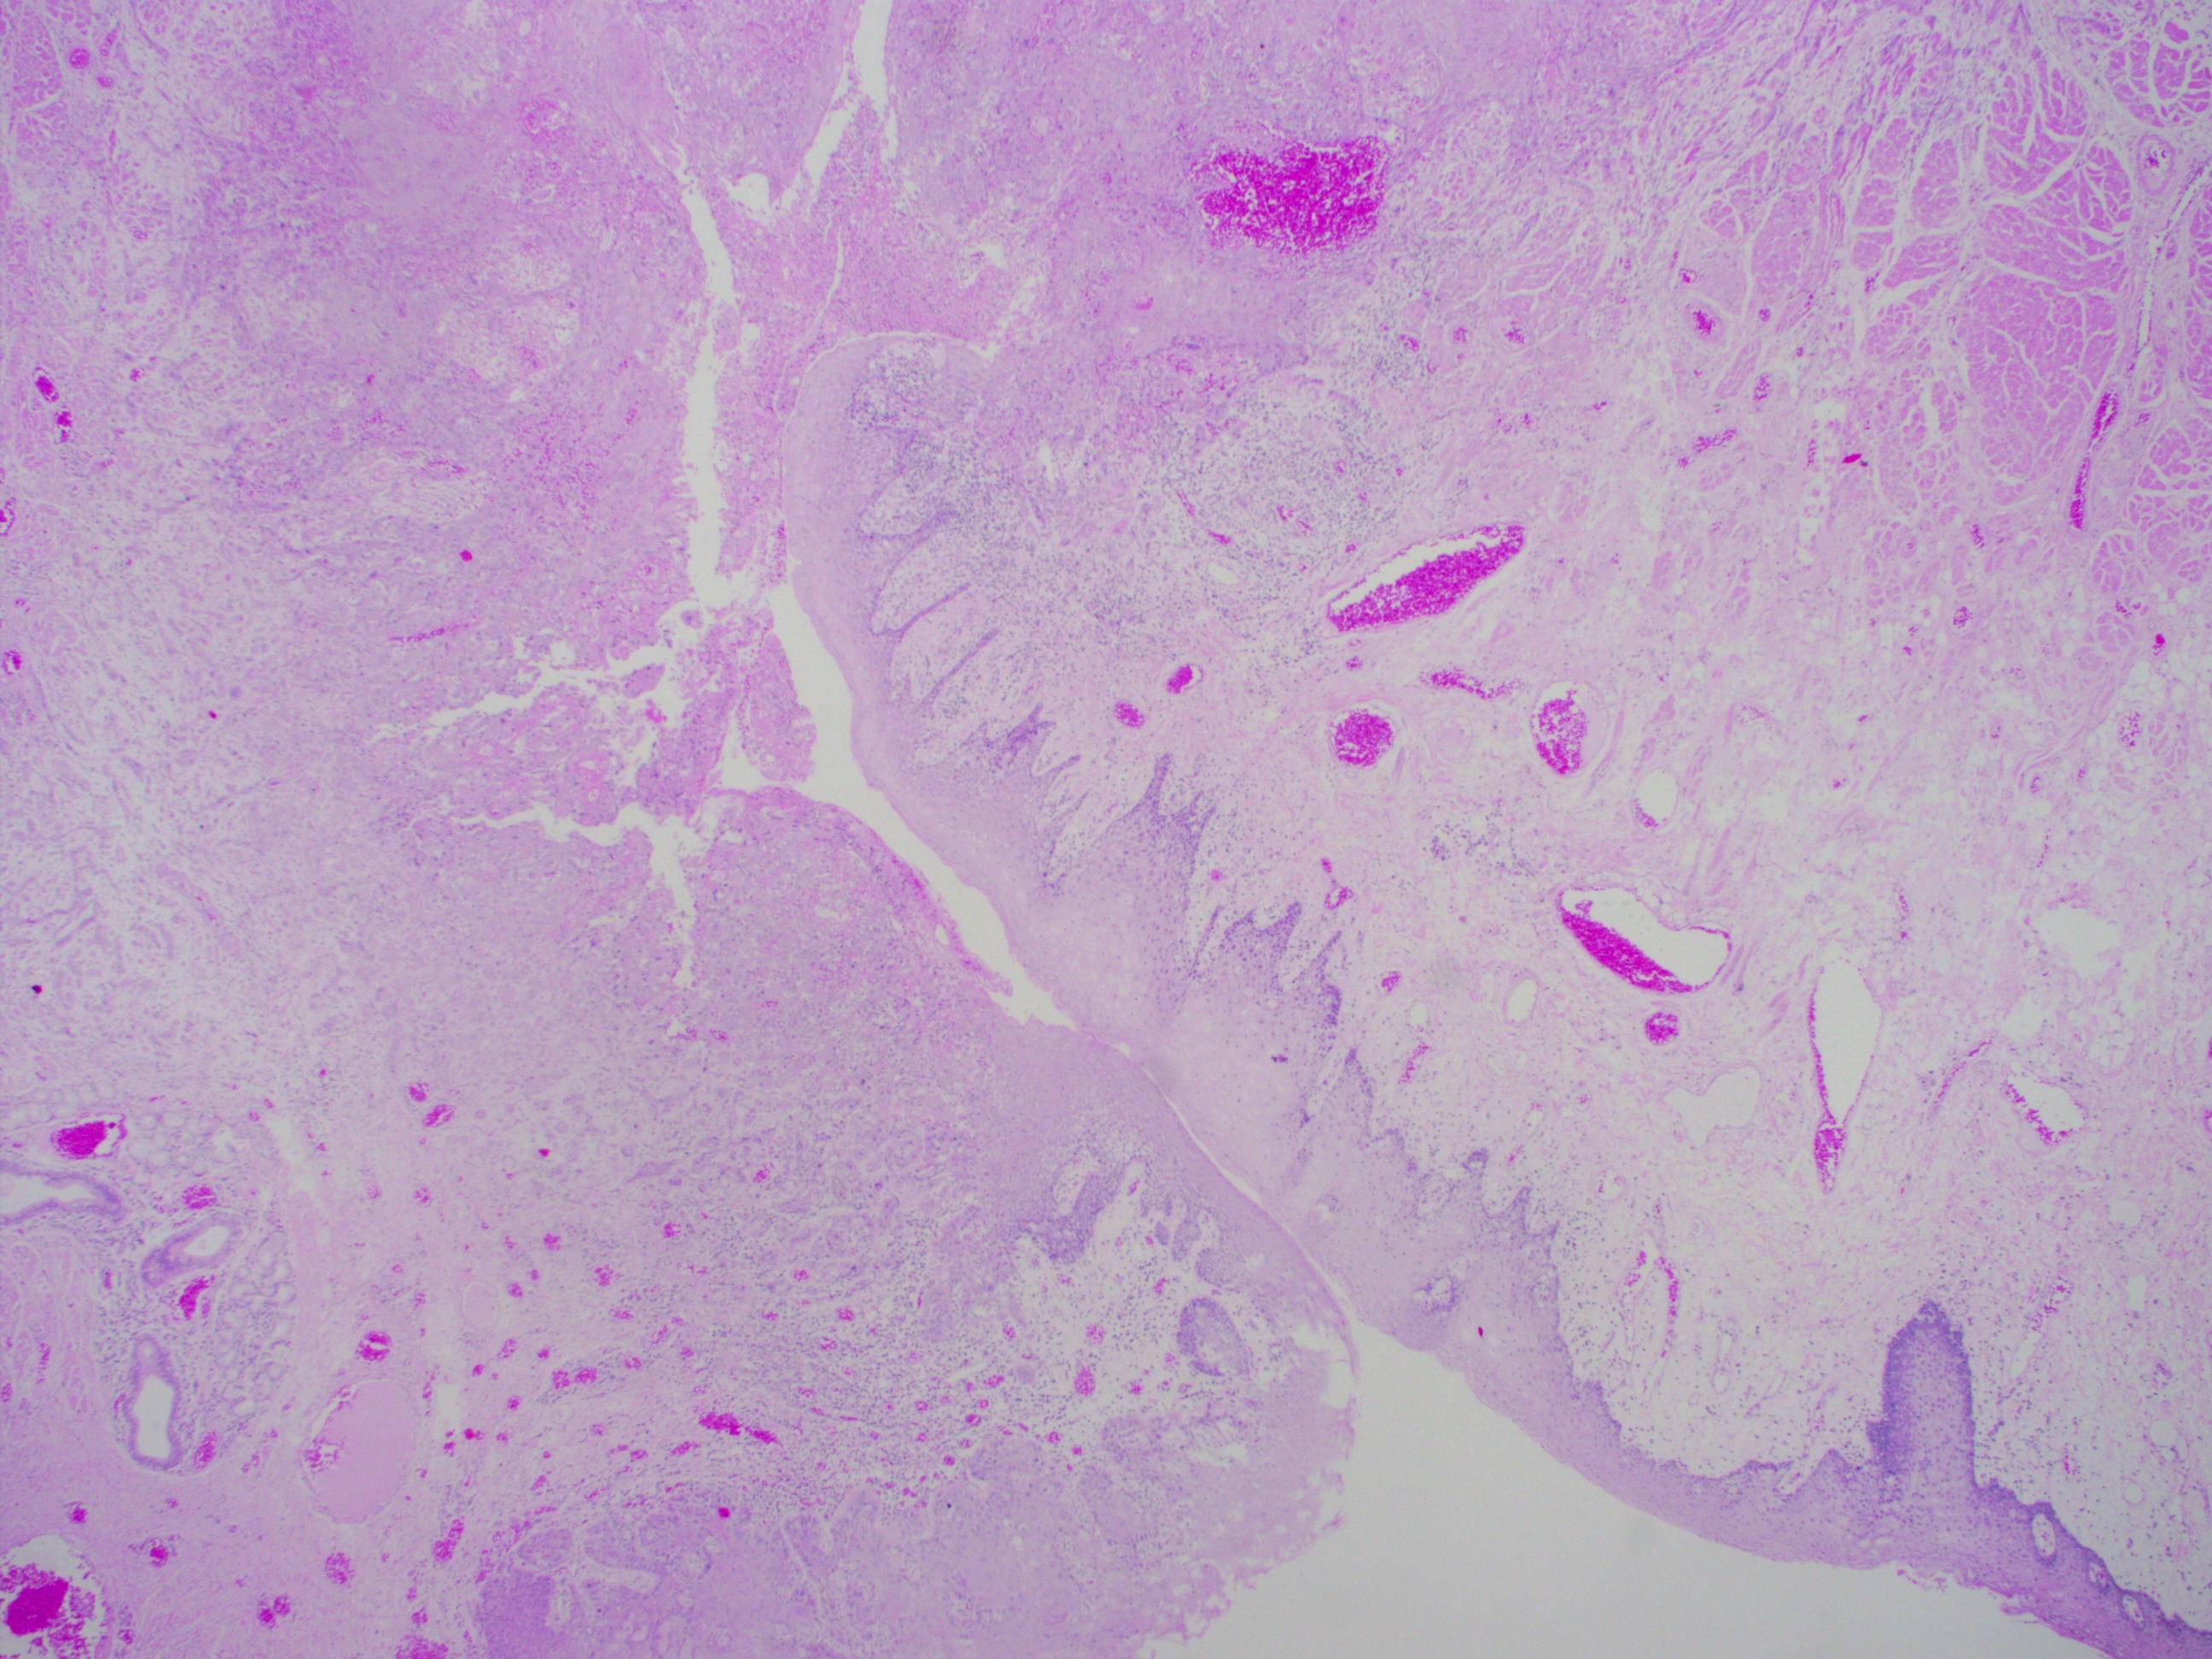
Above: total magnification 20×.
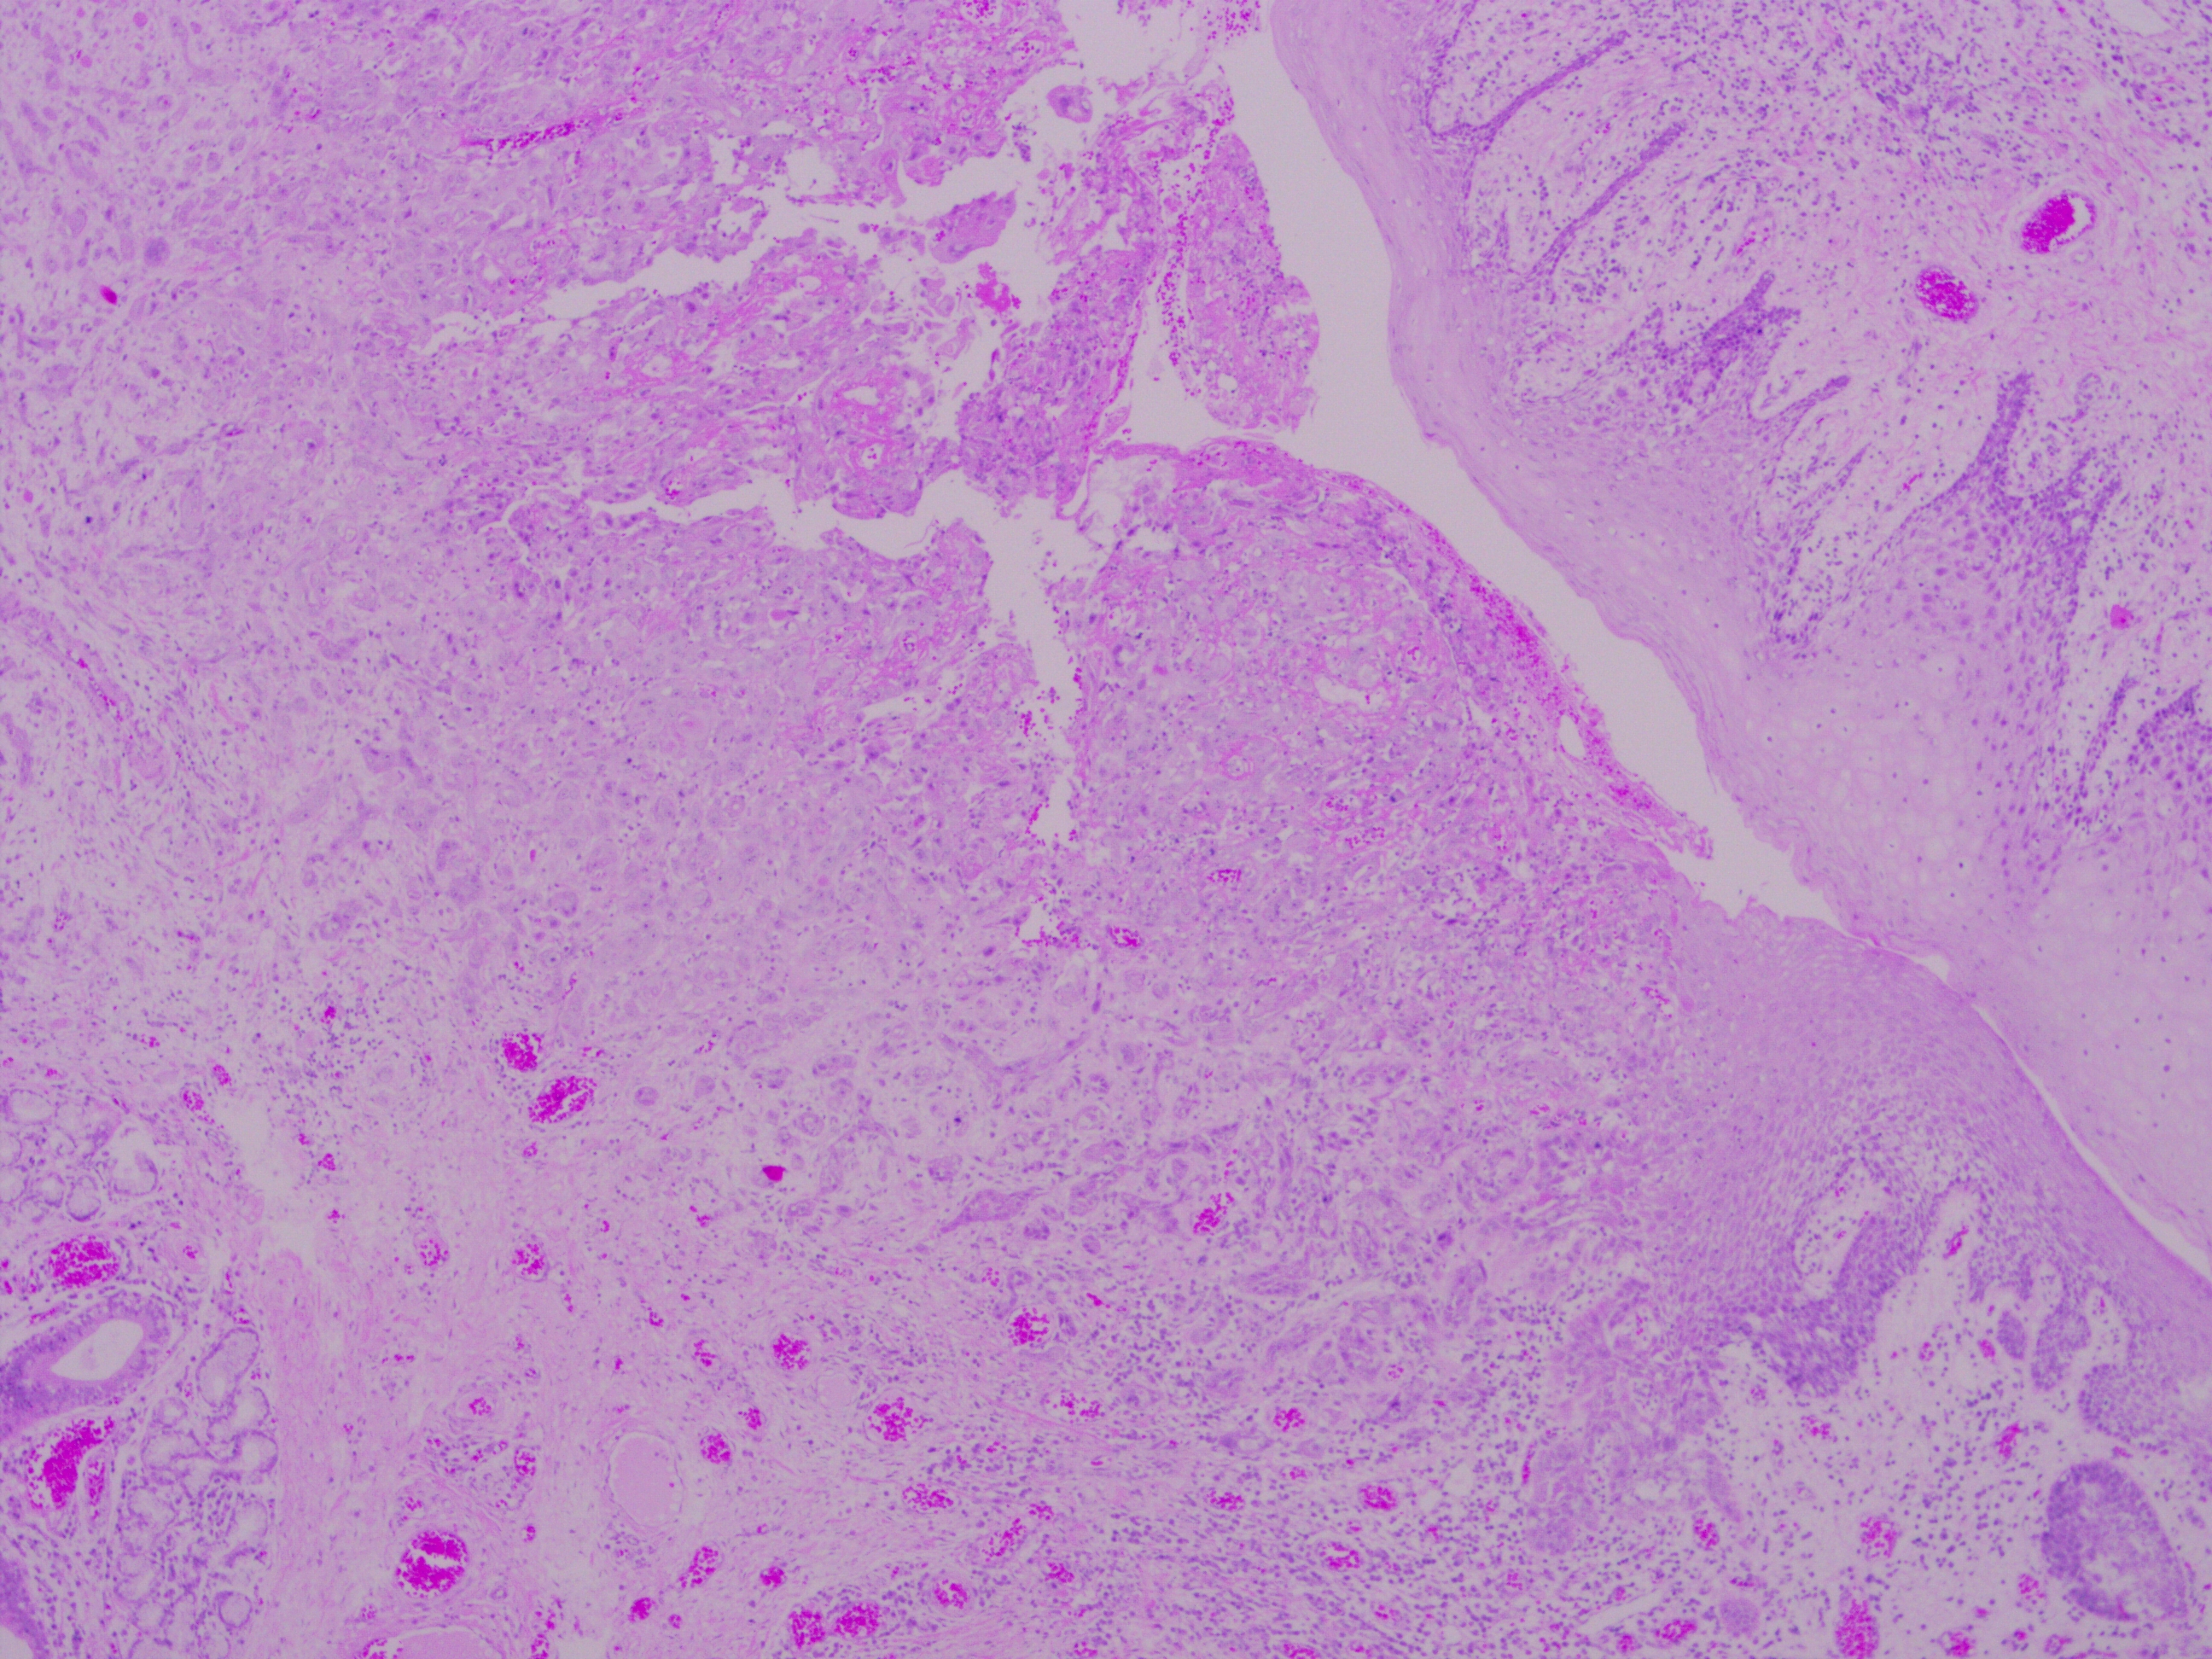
Above: total magnification 40×.
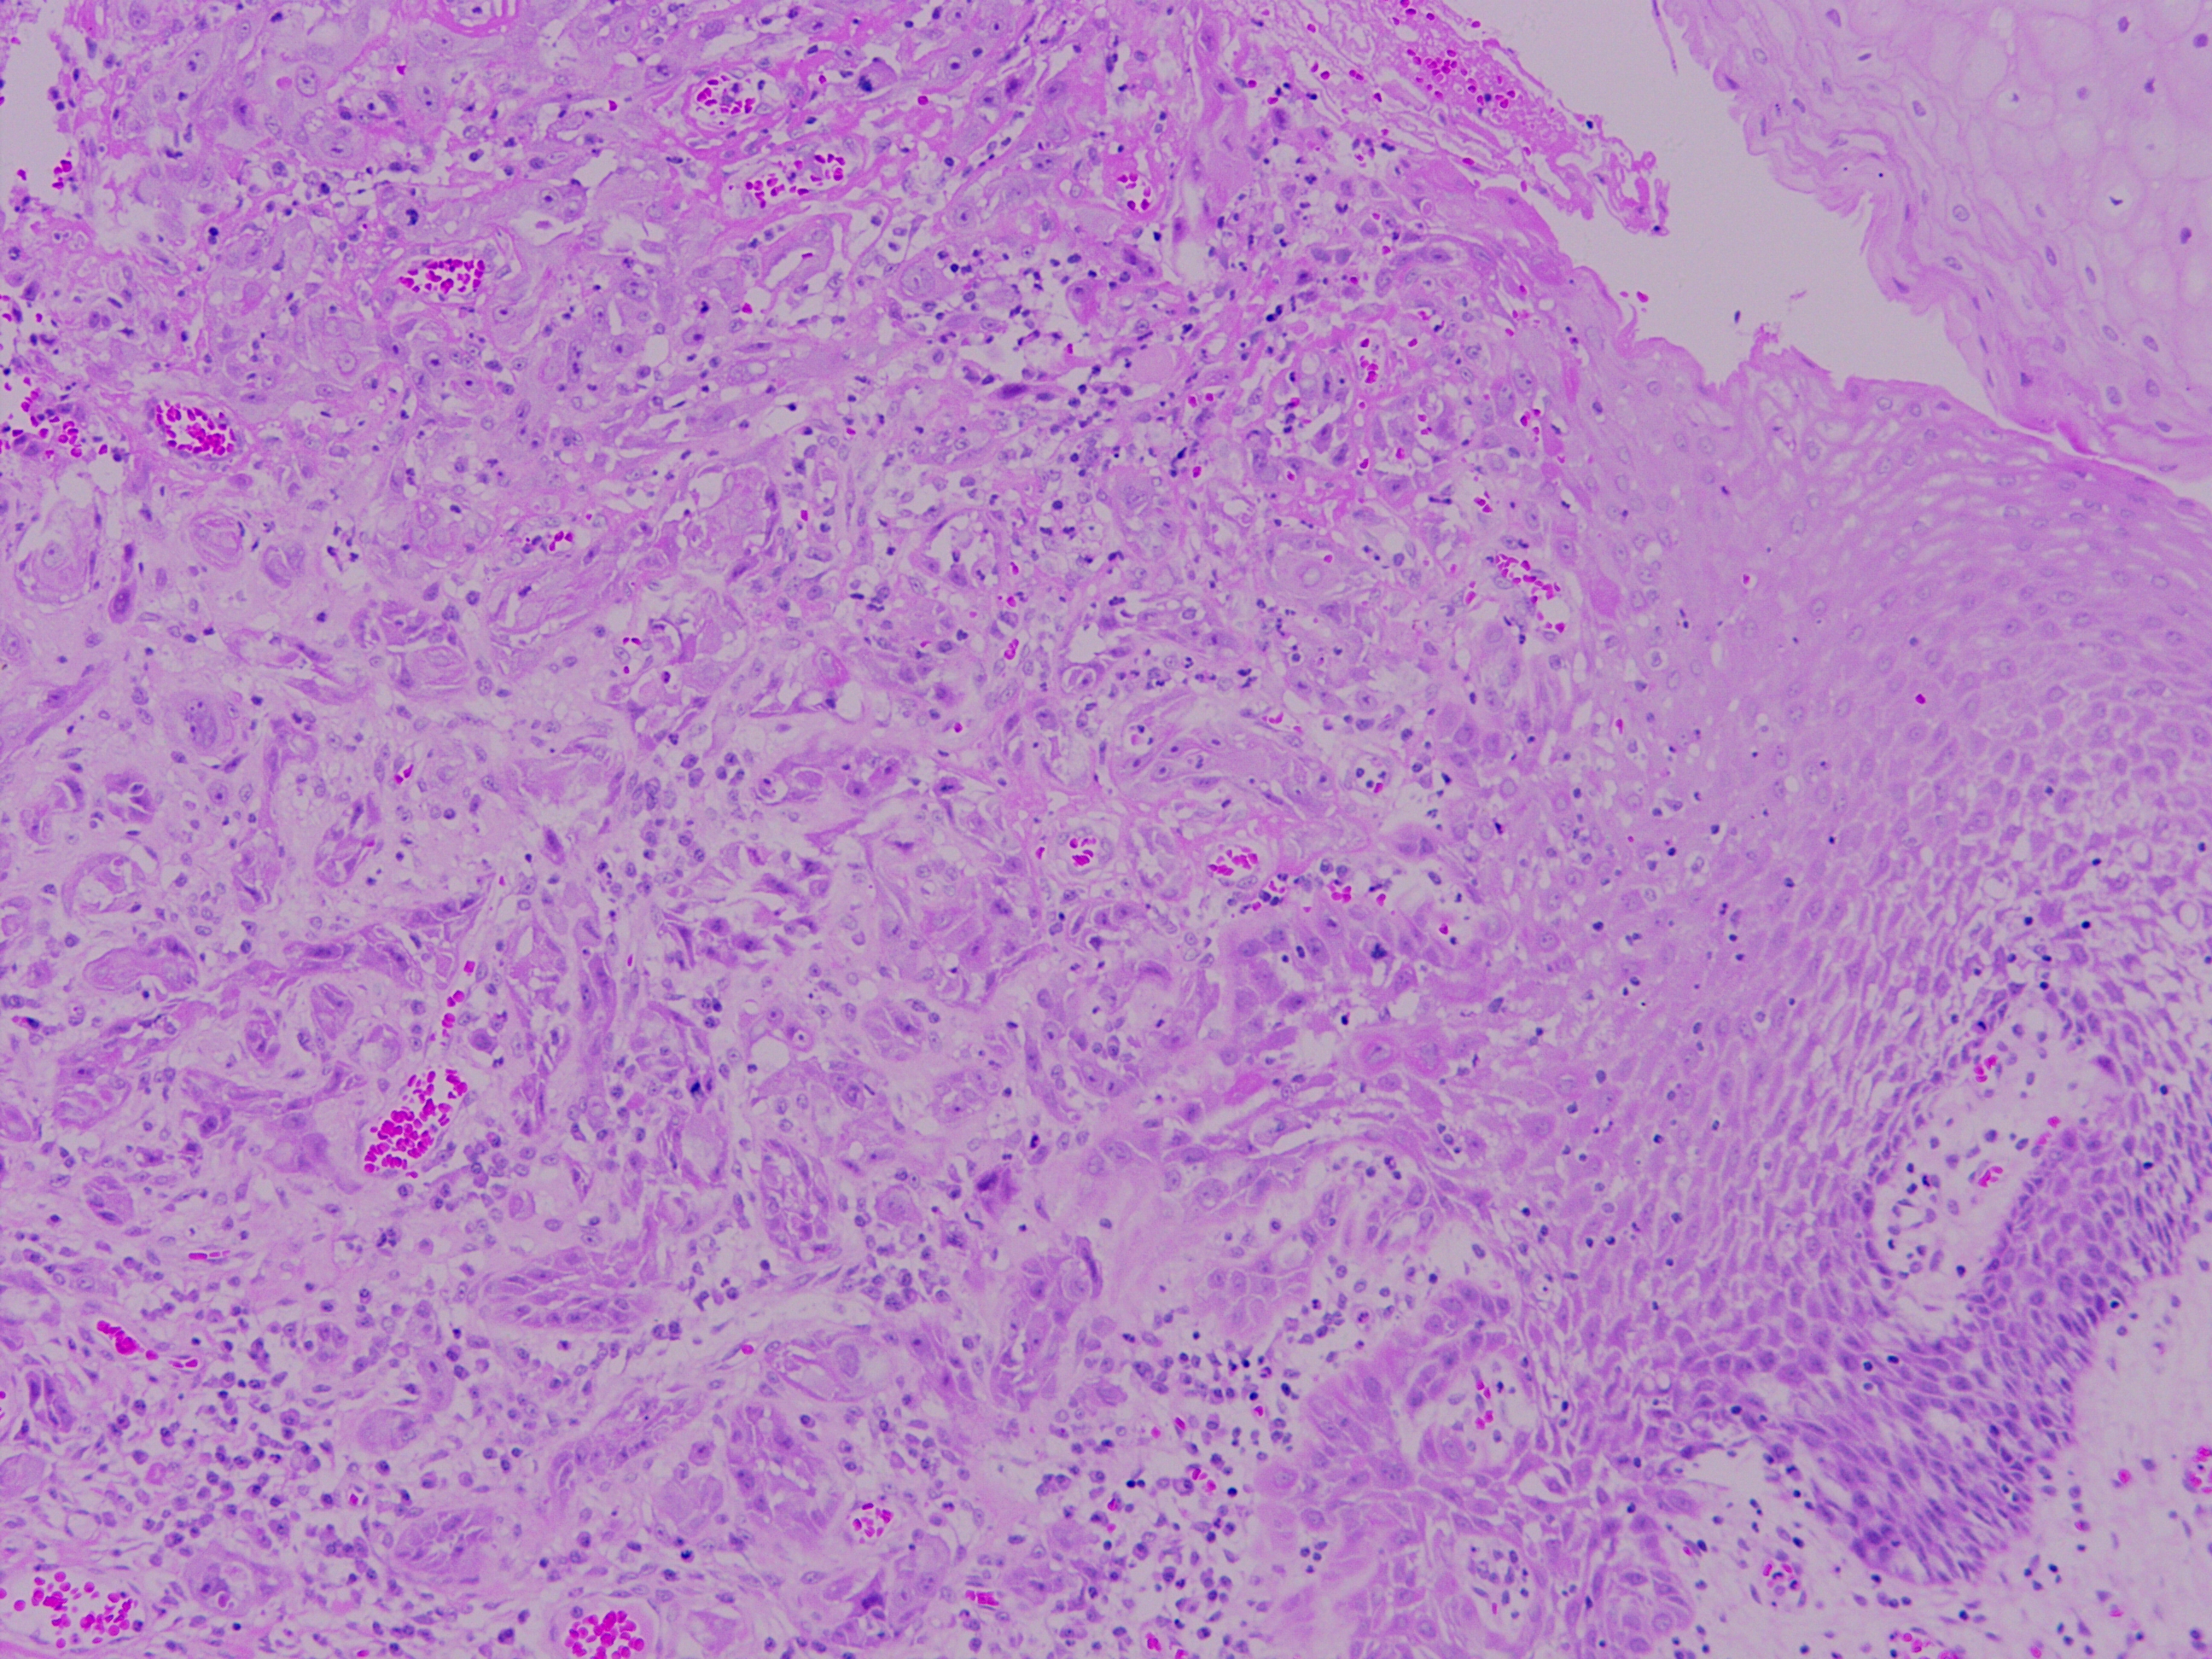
Above: total magnification 100×.
Hematoxylin and eosin section from the tongue, with the lesion photographed through the microscope.
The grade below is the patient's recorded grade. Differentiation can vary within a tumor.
{"diagnosis": "squamous cell carcinoma", "differentiation": "moderately differentiated"}